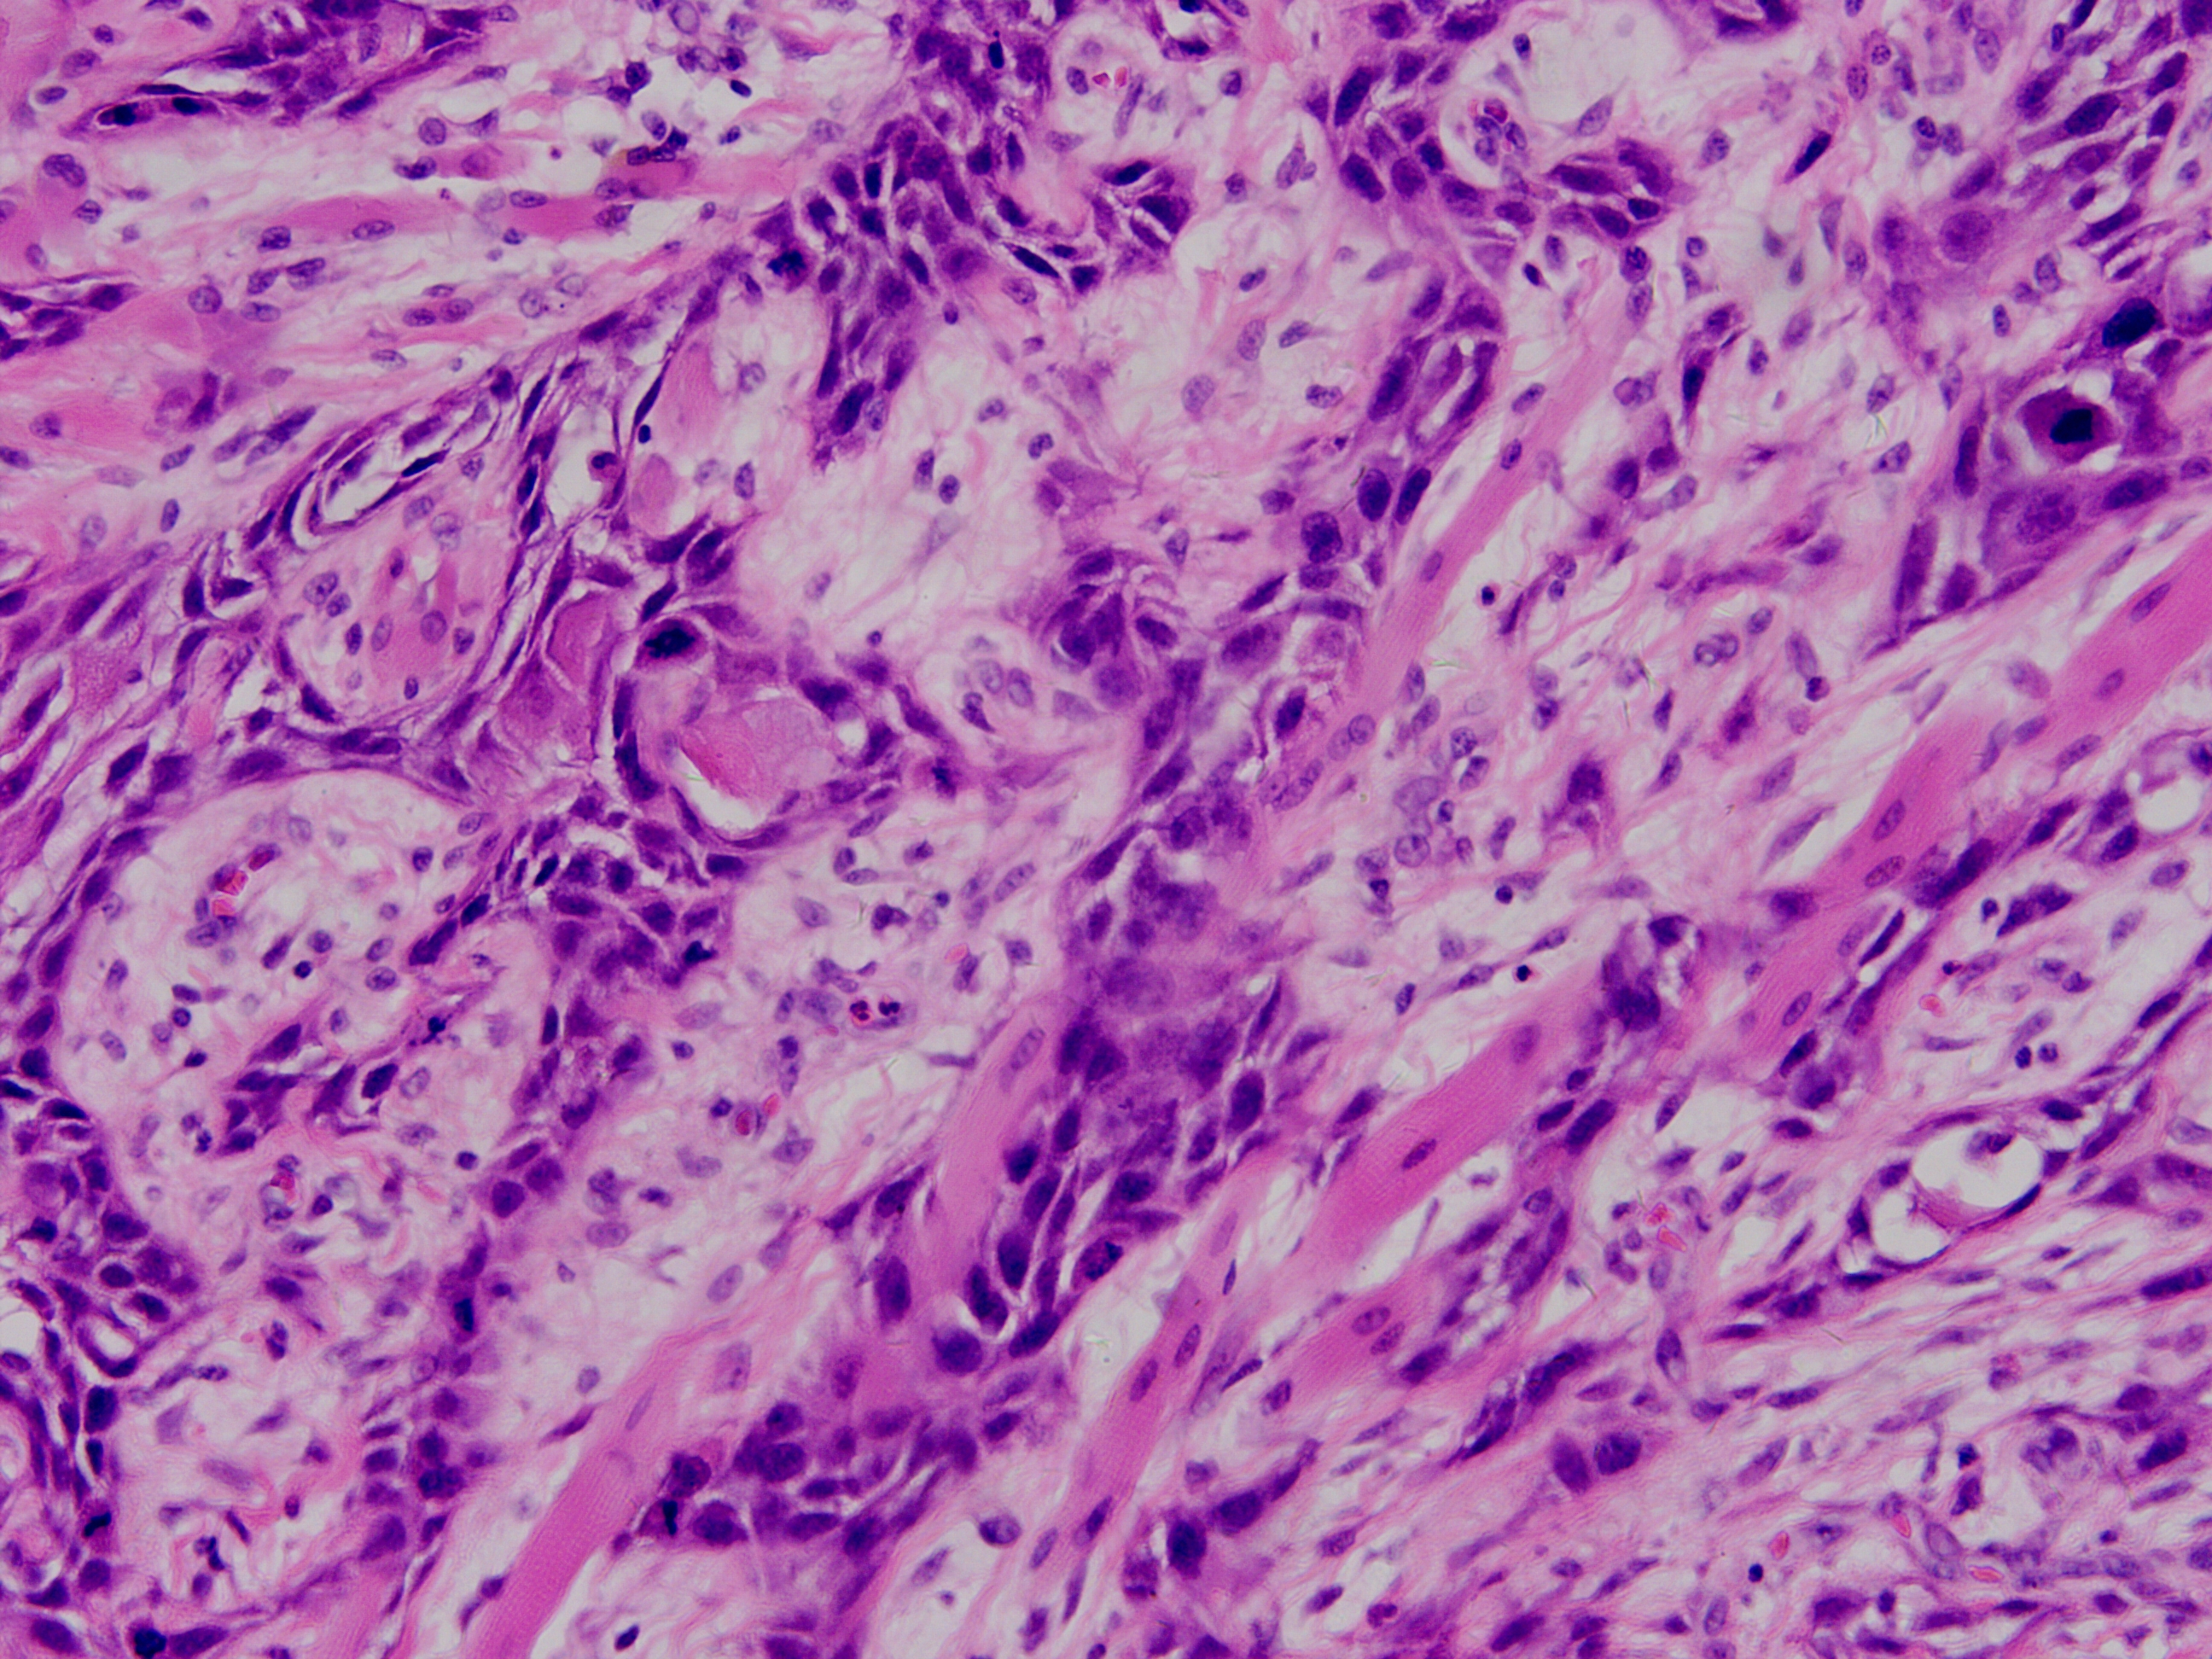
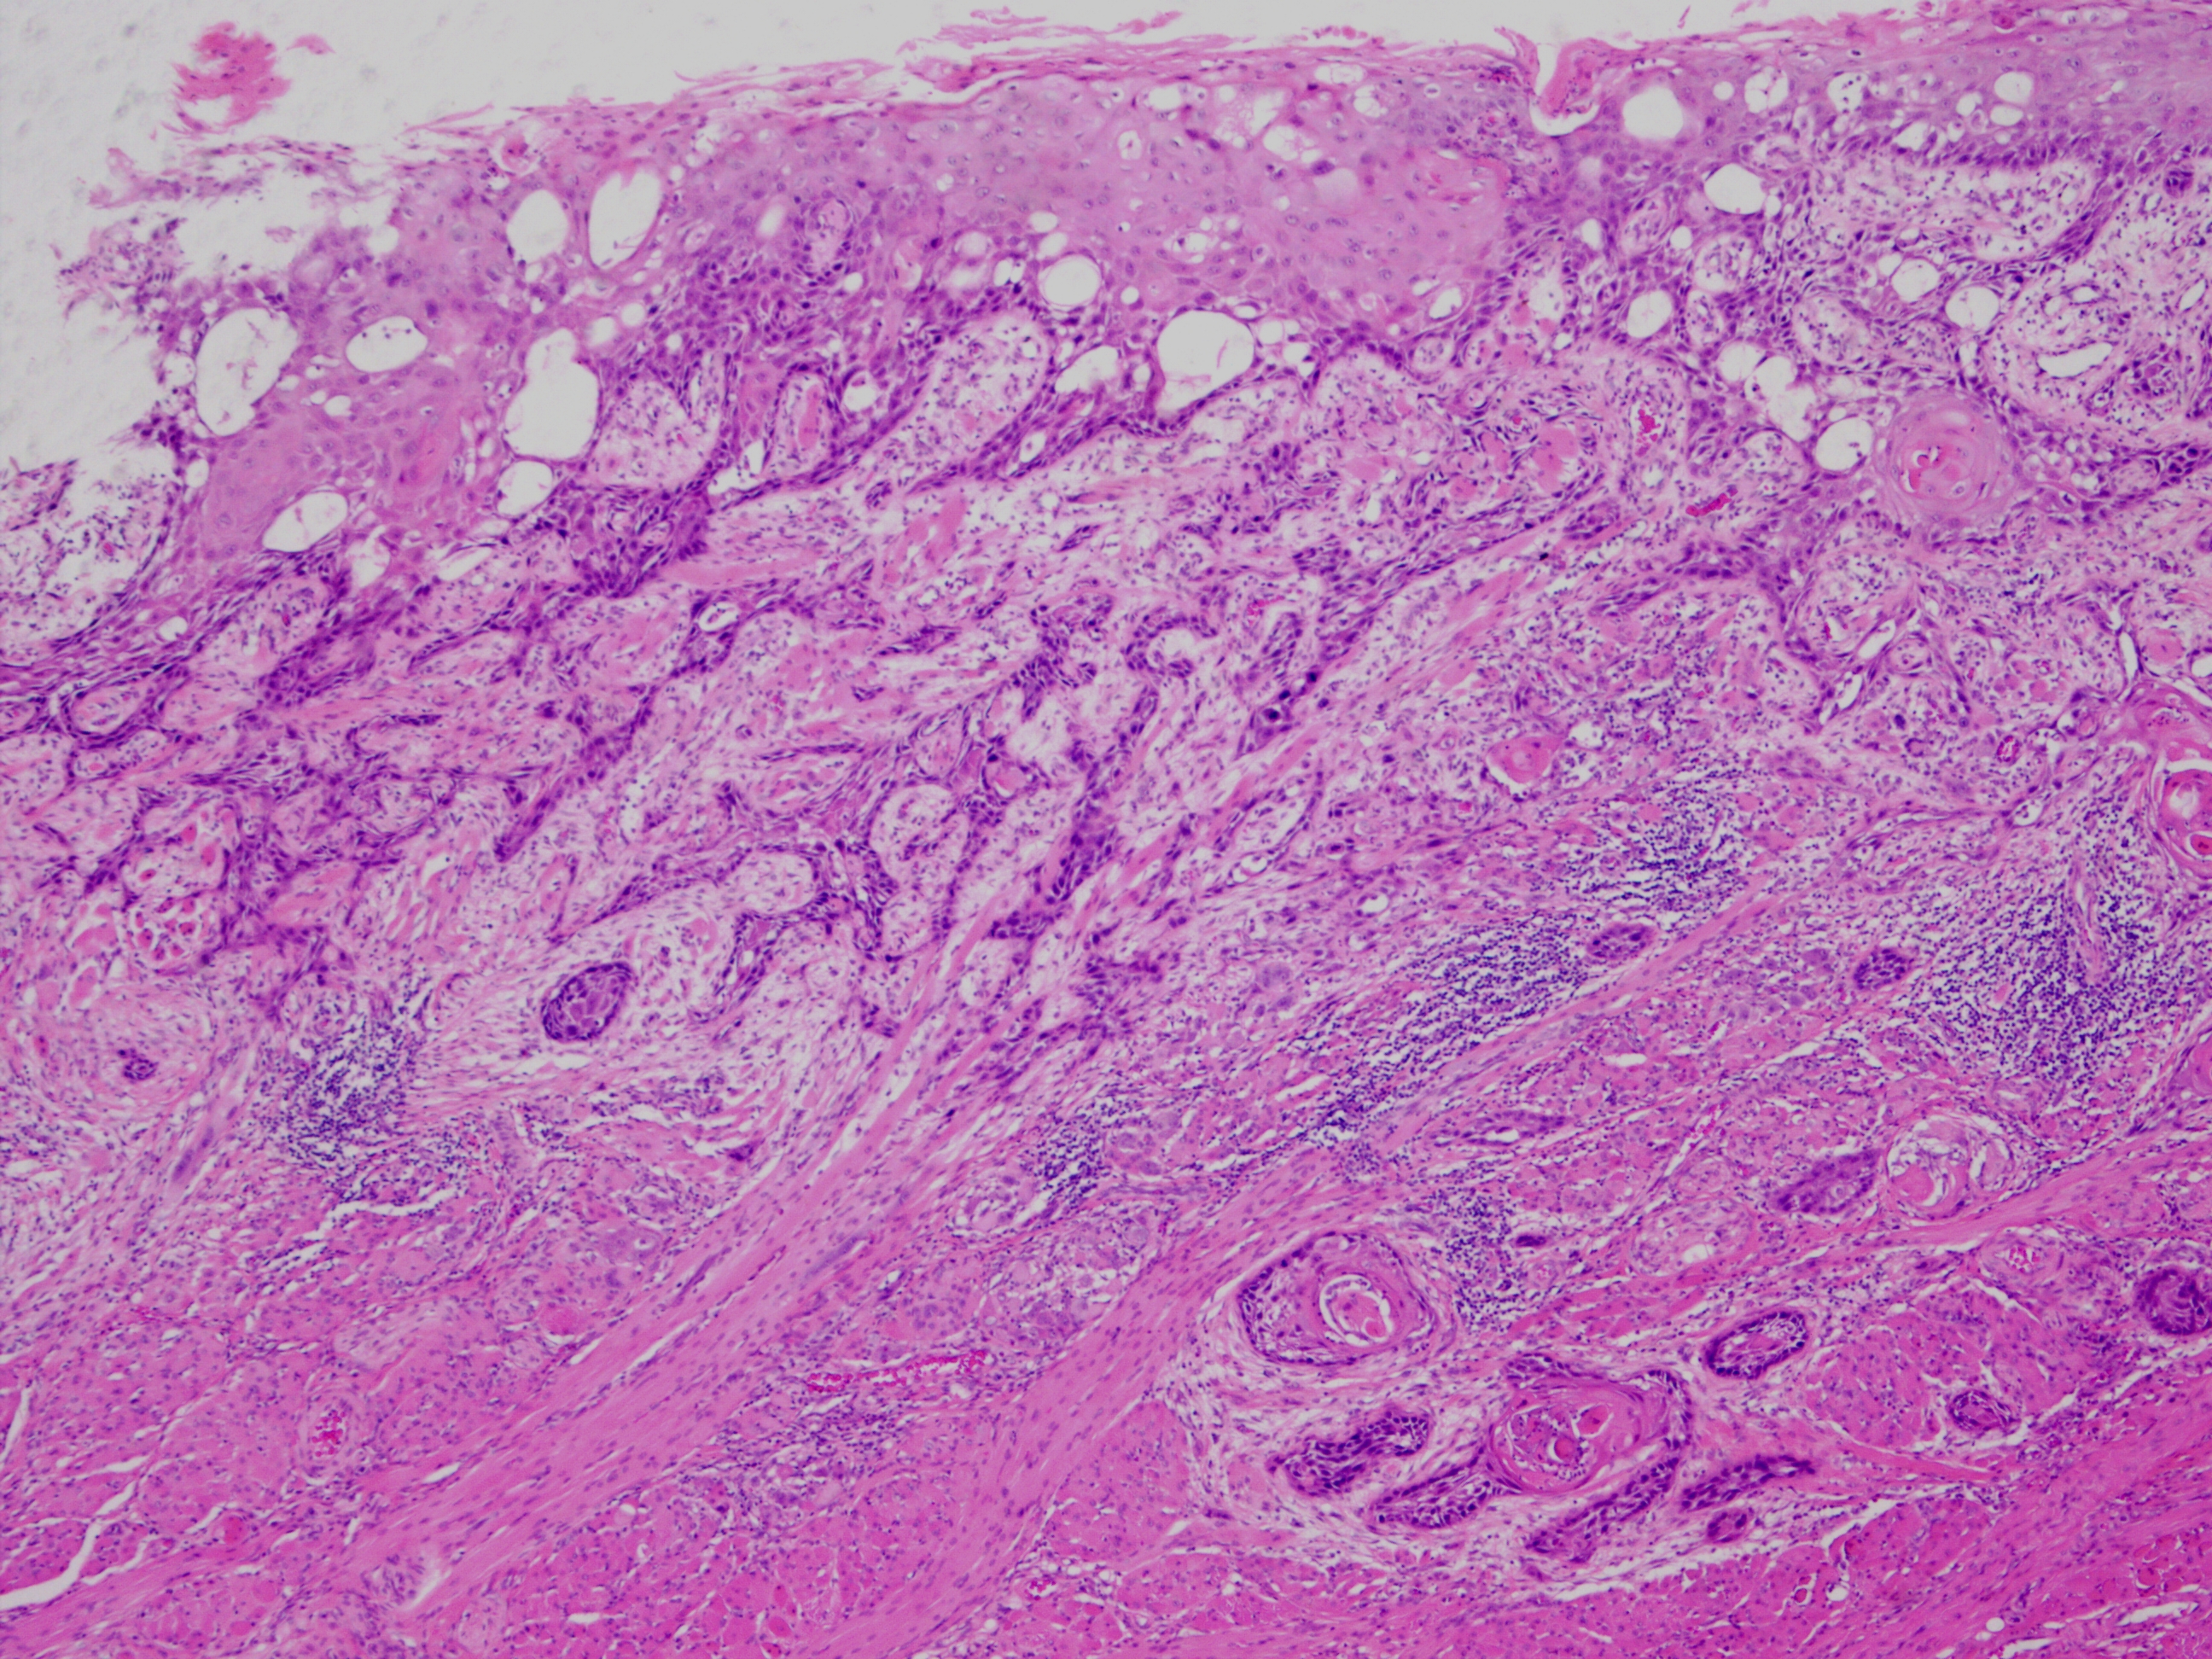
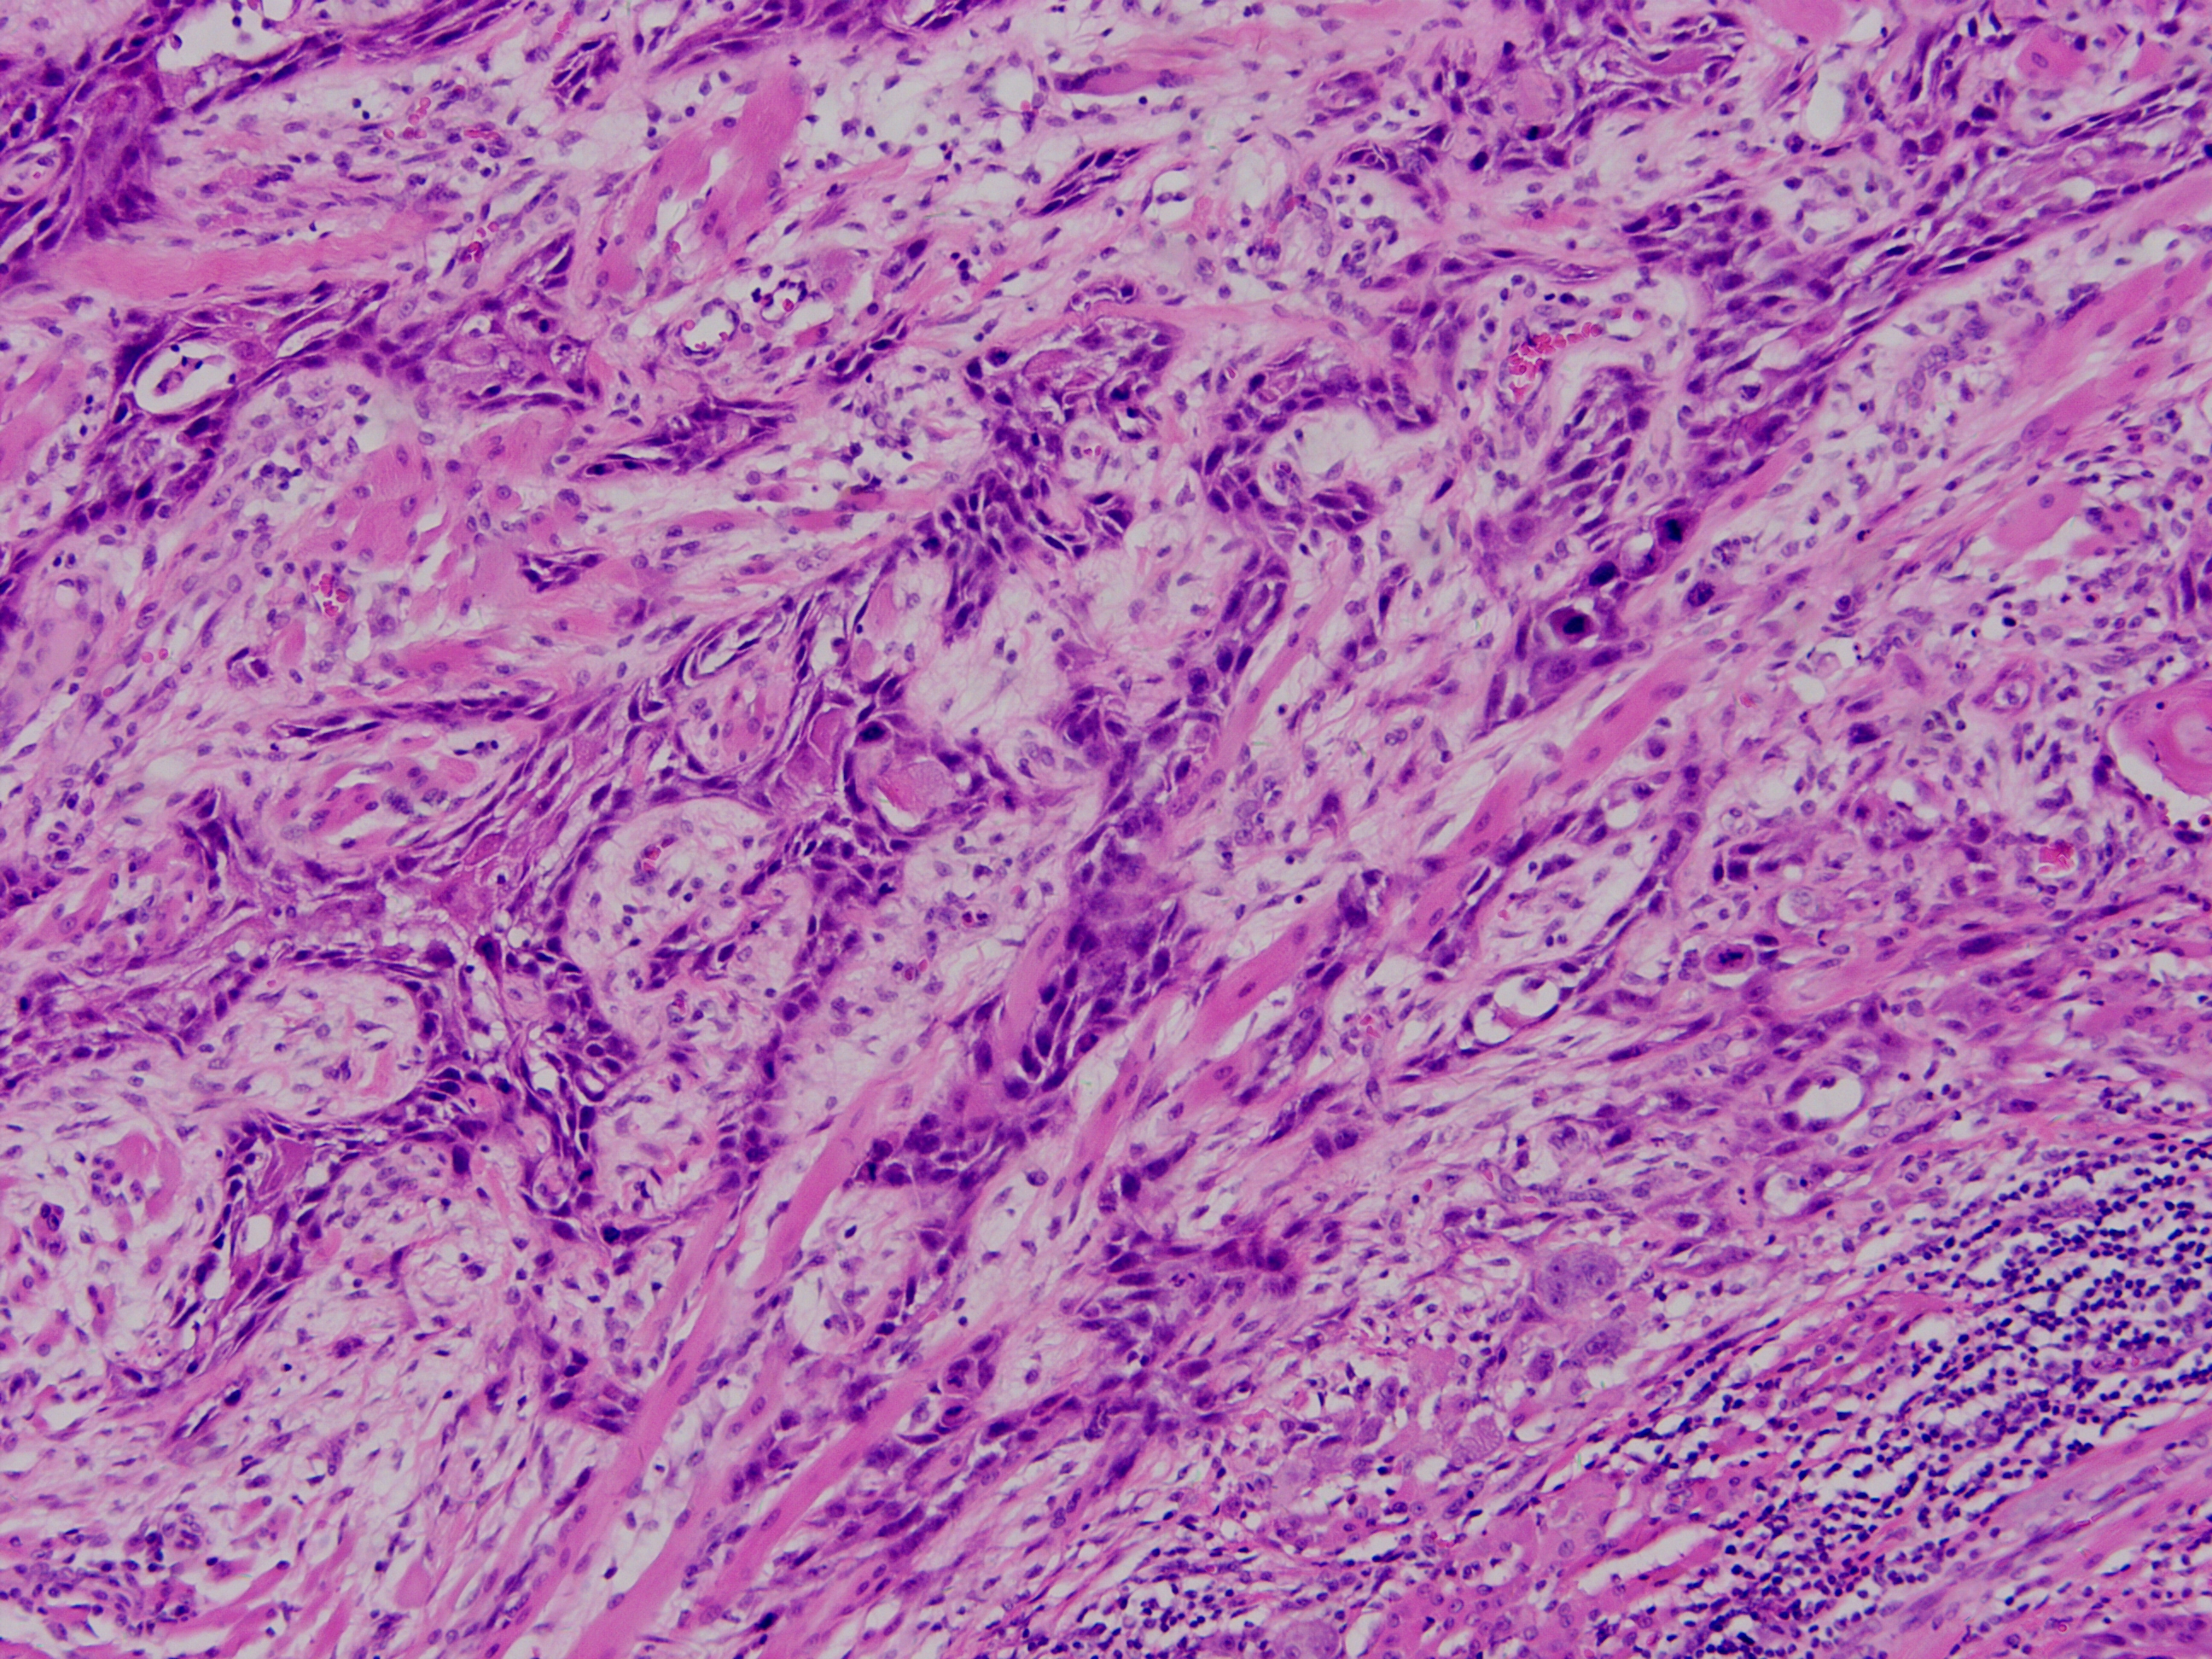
Hematoxylin and eosin section from the tongue, with the lesion photographed through the microscope at ×200, ×40 and ×100, in that order.
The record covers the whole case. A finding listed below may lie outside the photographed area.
The recorded diagnosis is squamous cell carcinoma (SCC), moderately differentiated. The record does not list perineural invasion, vascular invasion or regional lymph node metastasis. The surgical margin was recorded as negative.